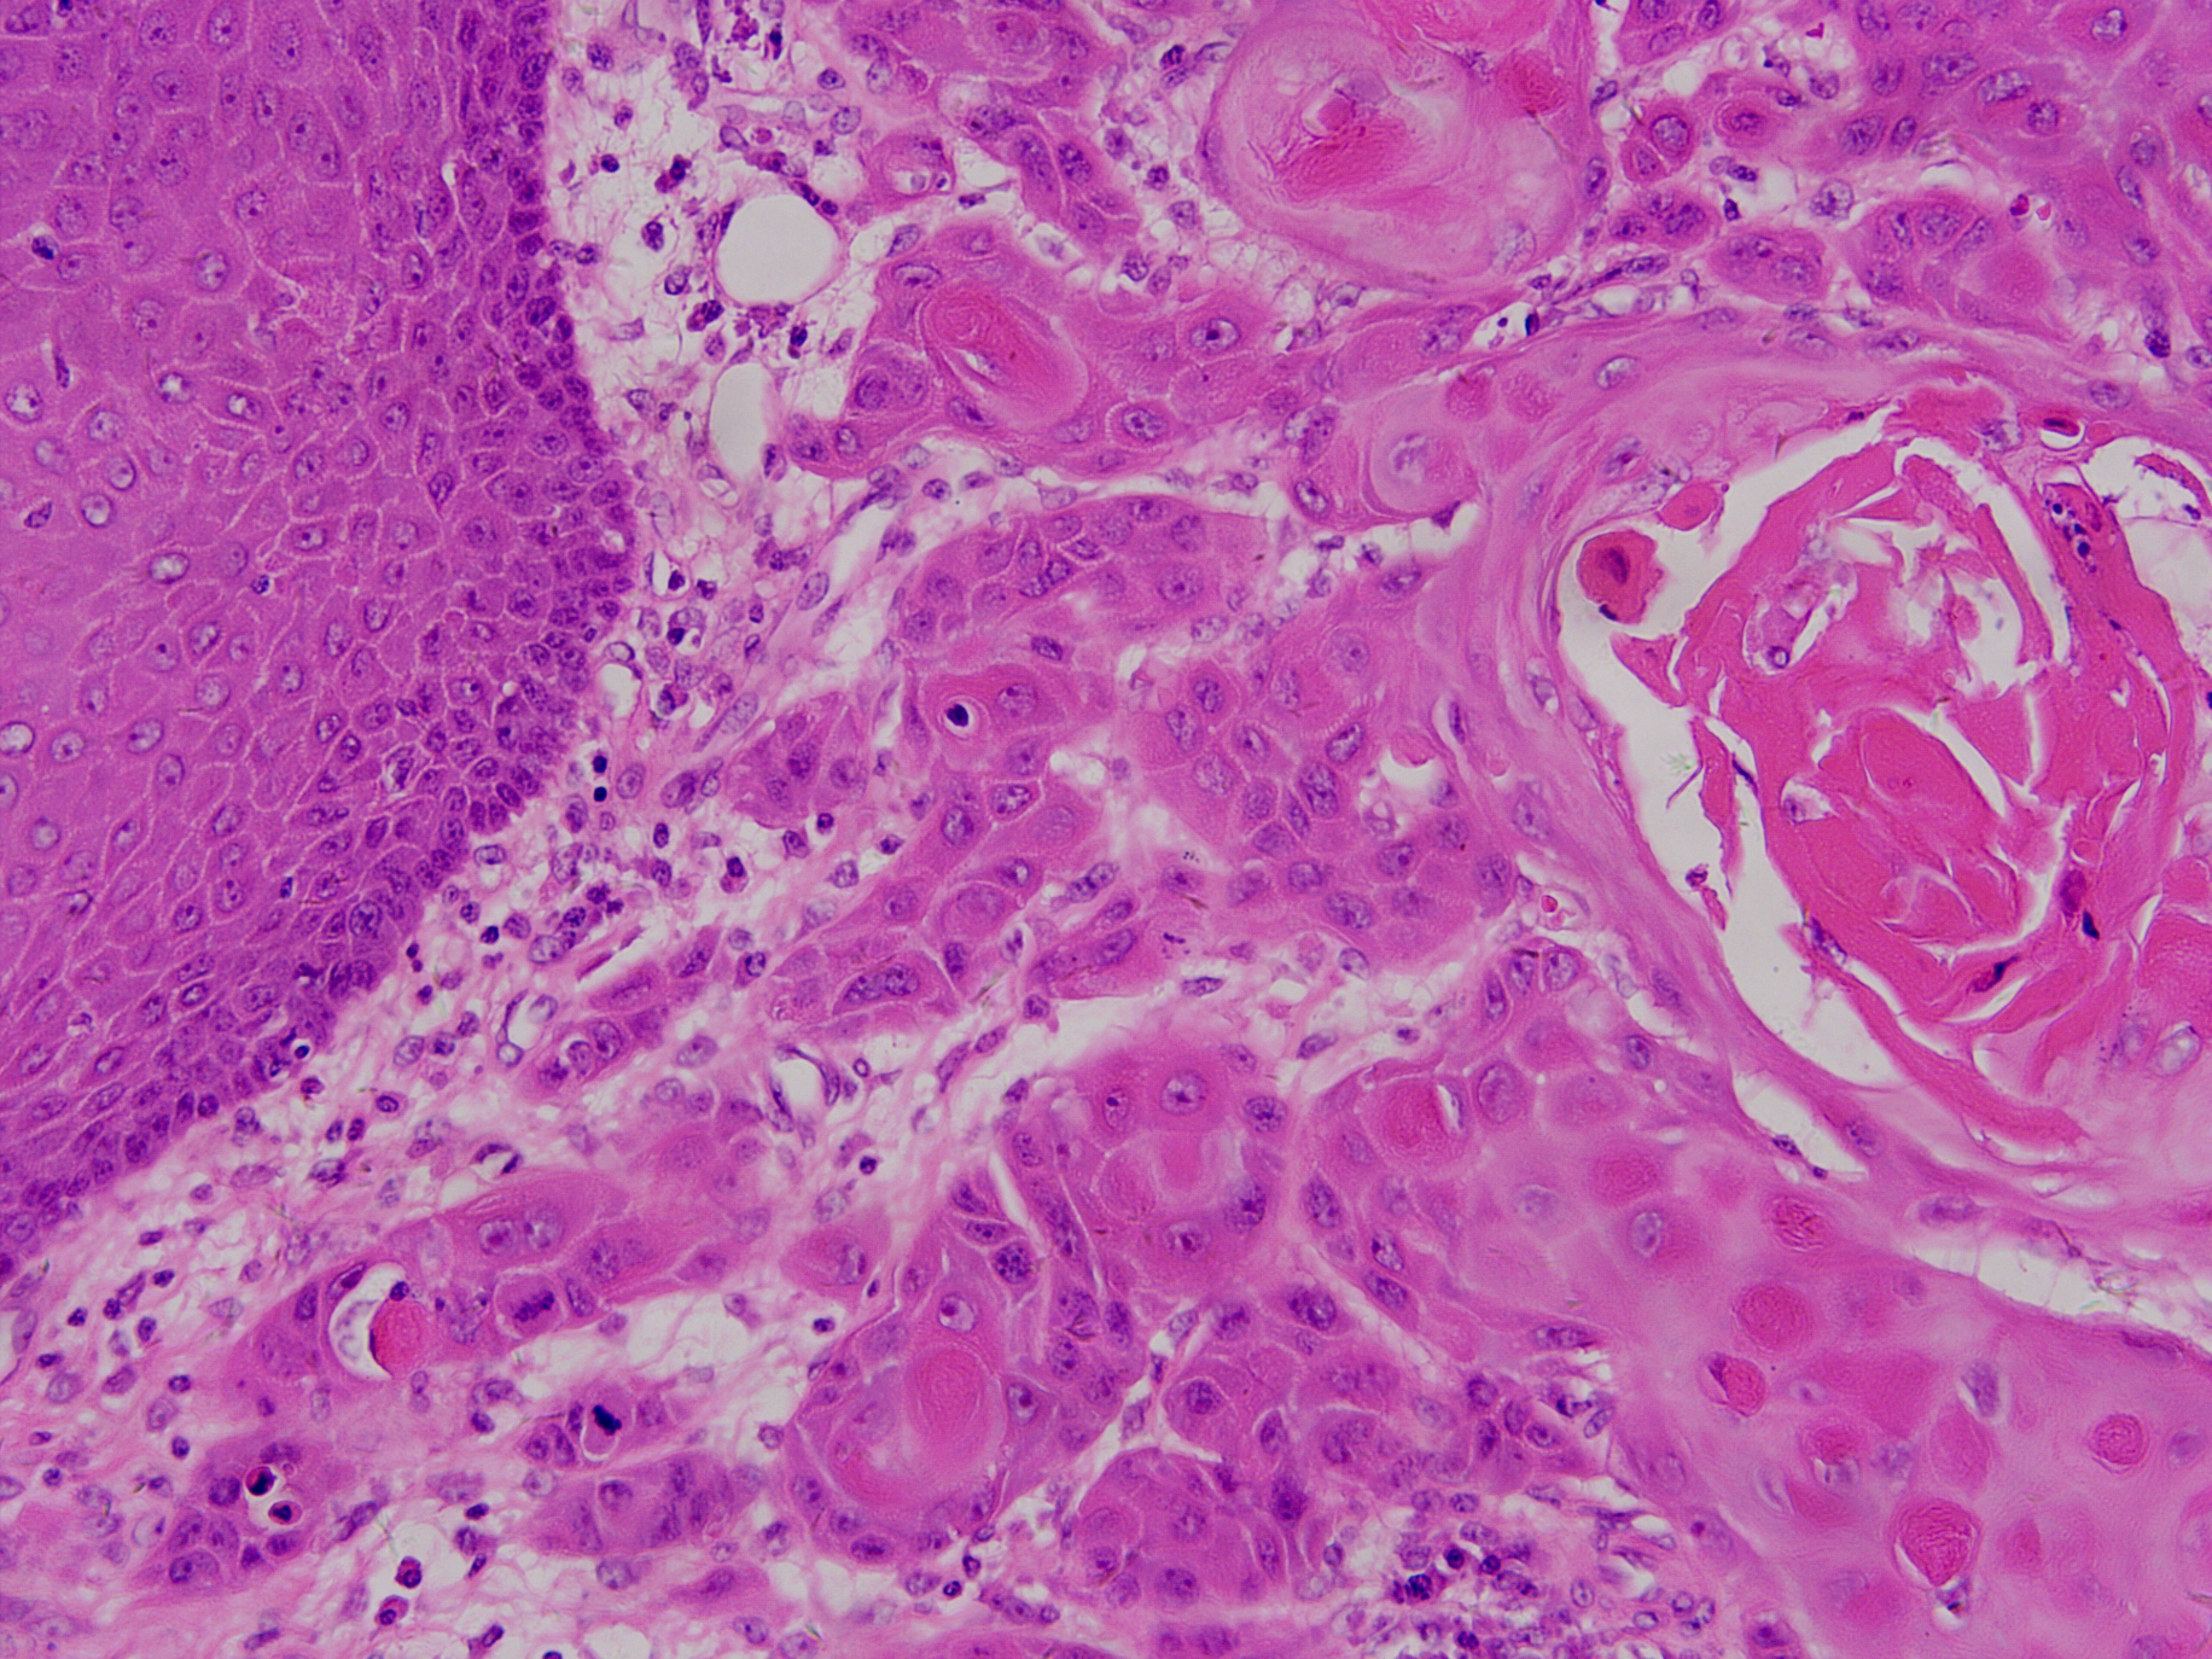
Image 1: H&E stain, original magnification x200.
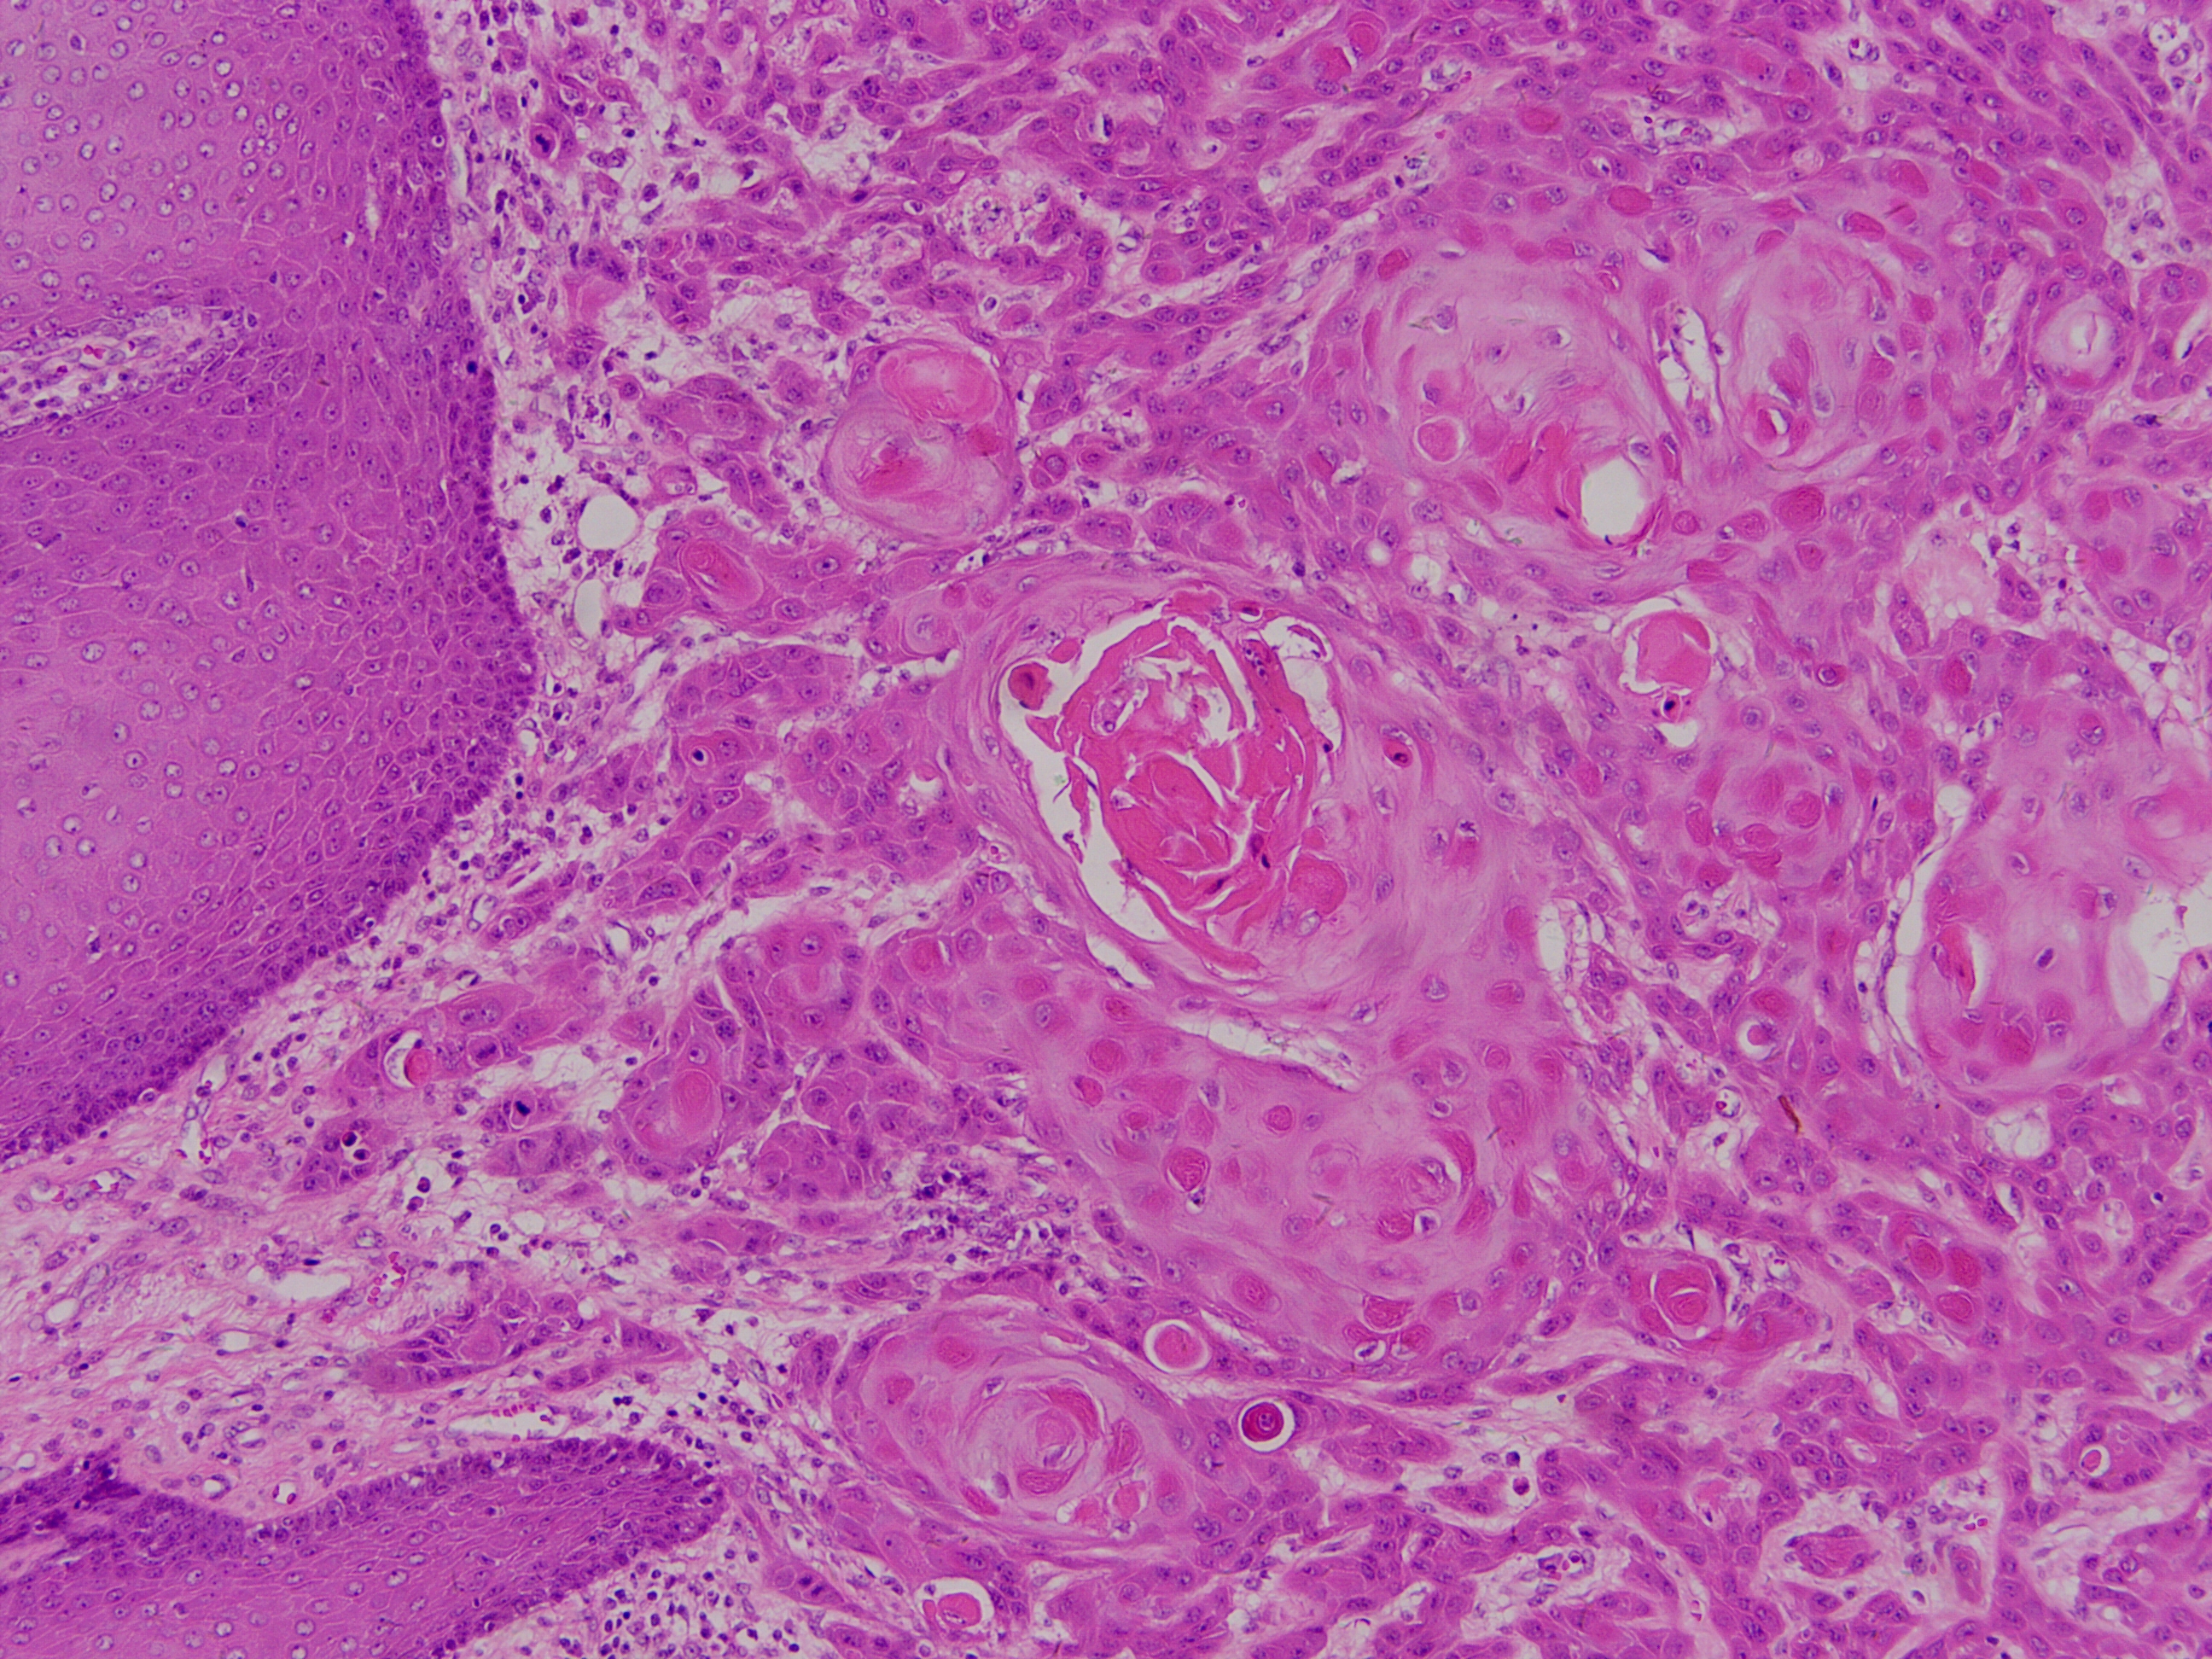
Image 2: H&E stain, original magnification x100.
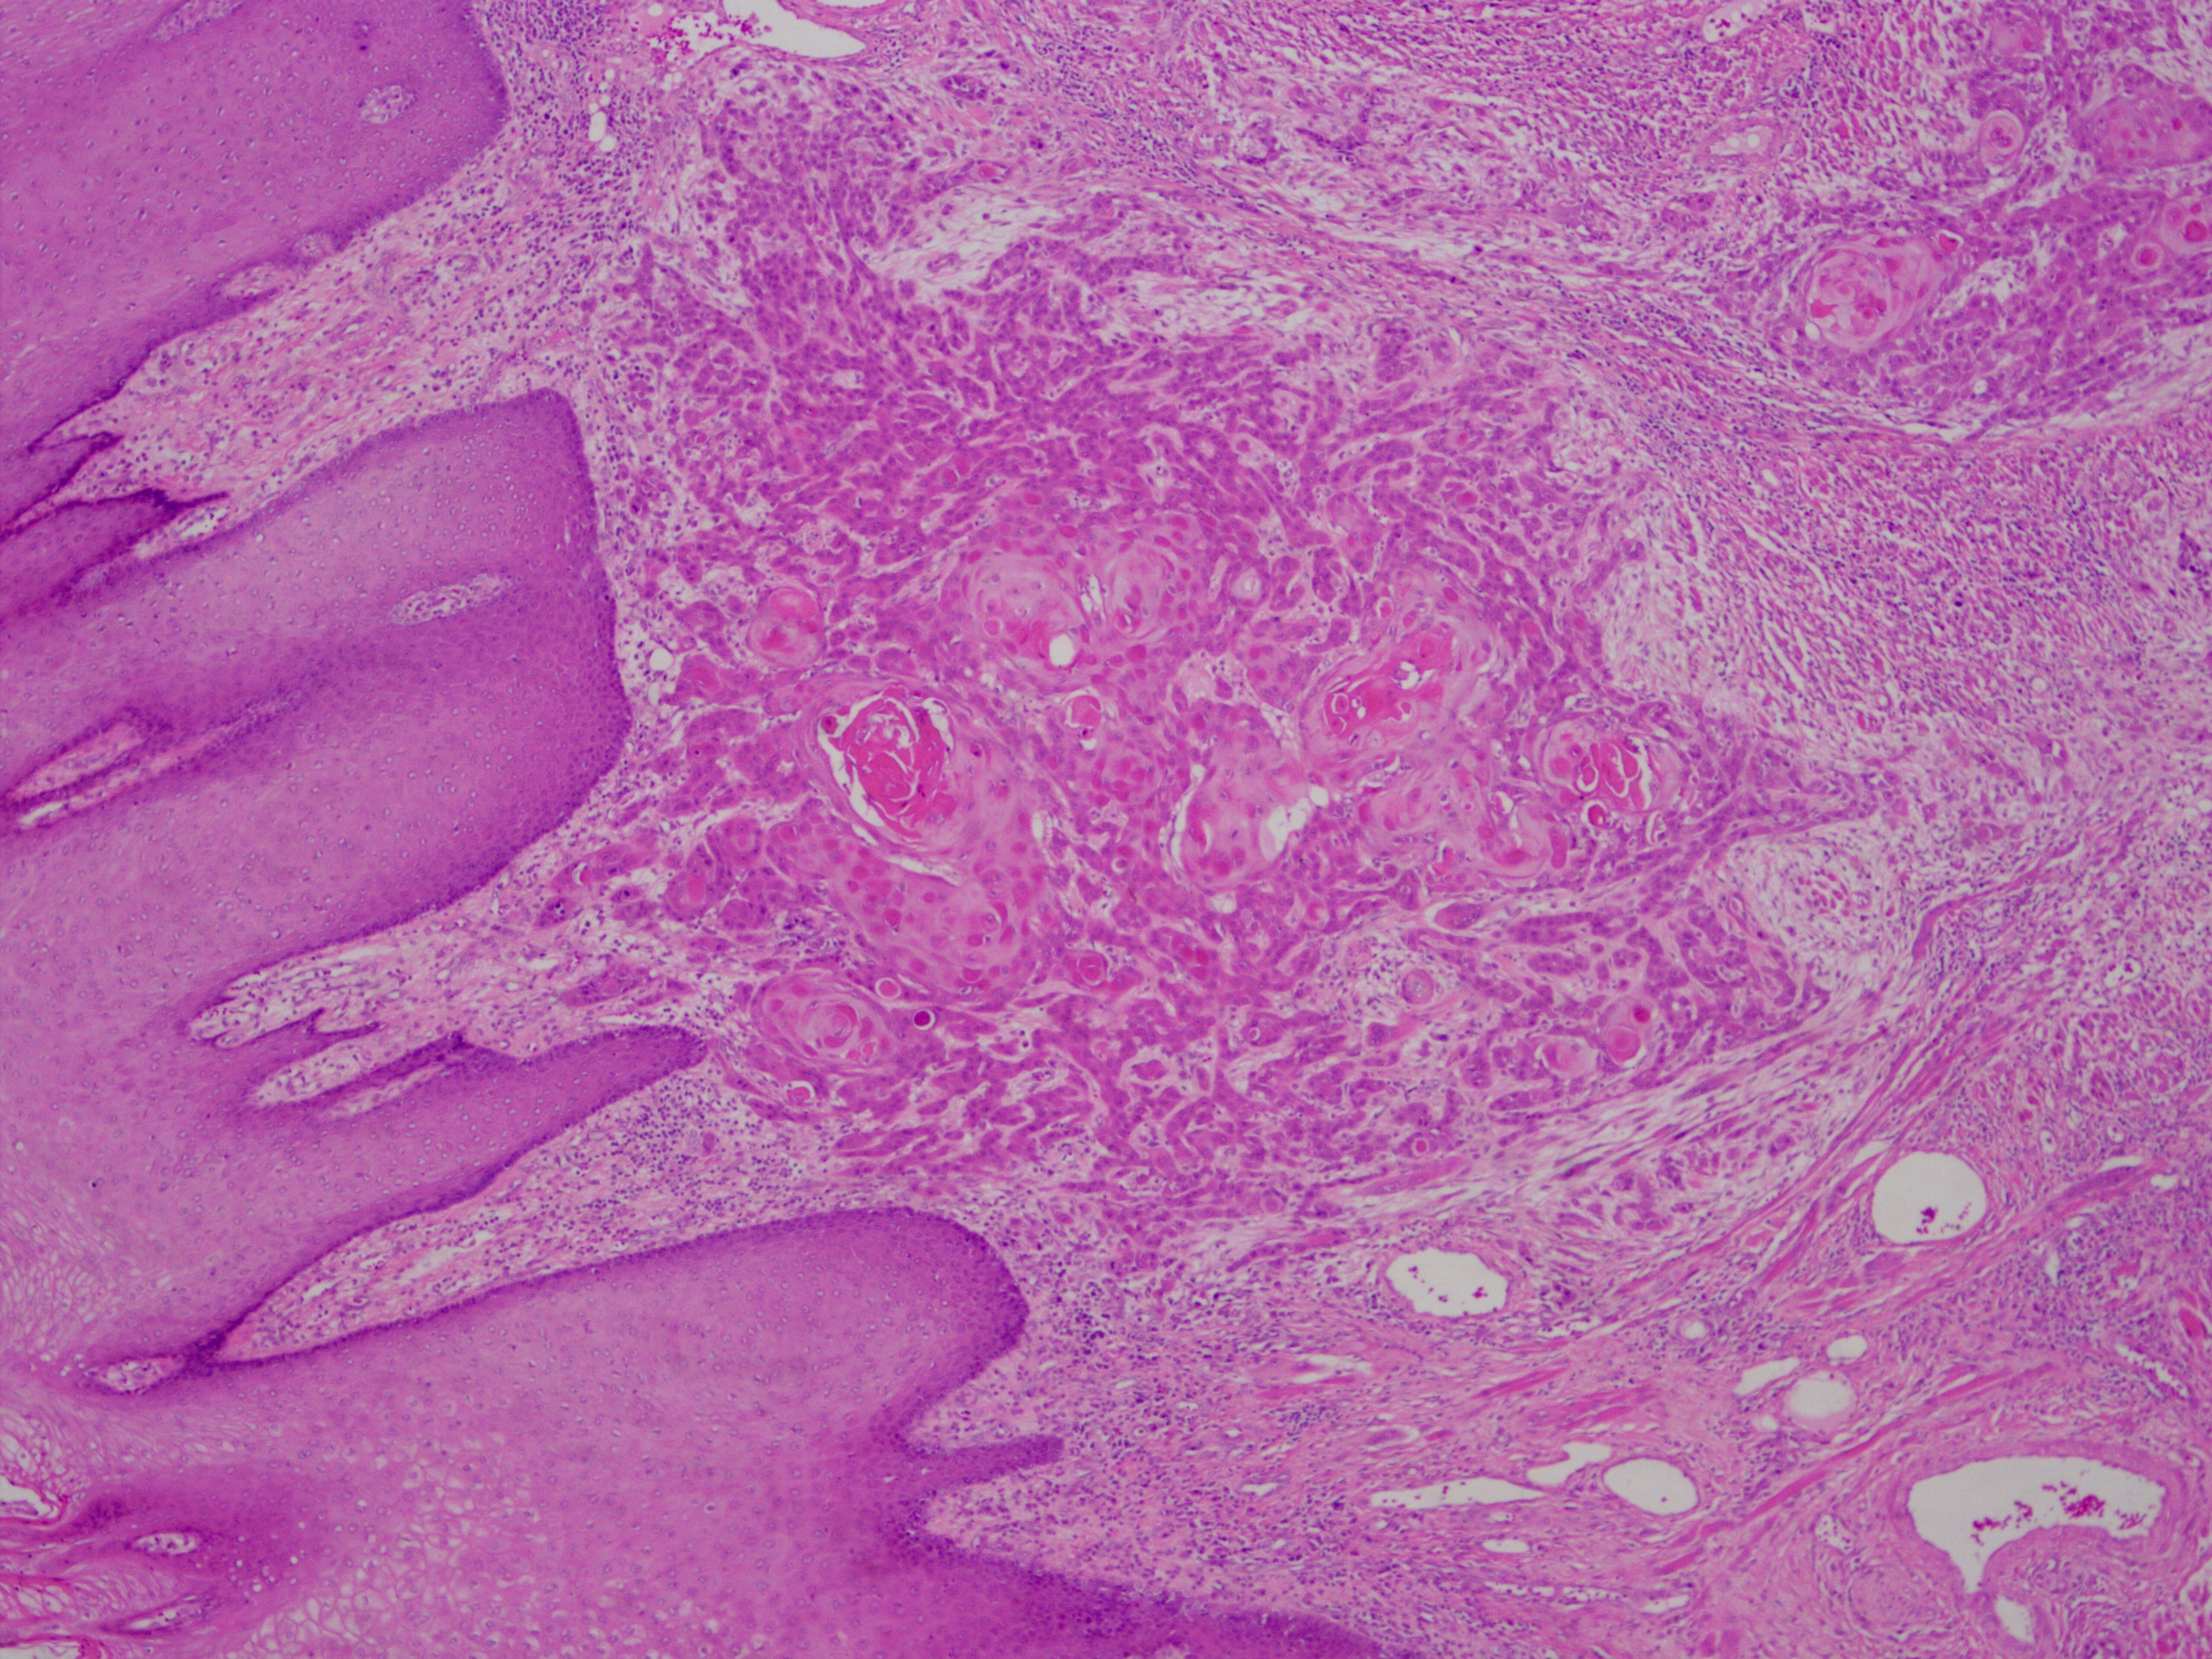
Image 3: H&E stain, original magnification x40.
Histology of a lesion of the tongue (H&E). The pathologist photographed the lesion.
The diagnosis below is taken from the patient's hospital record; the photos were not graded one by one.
Diagnosis: oral squamous cell carcinoma
Differentiation: well differentiated